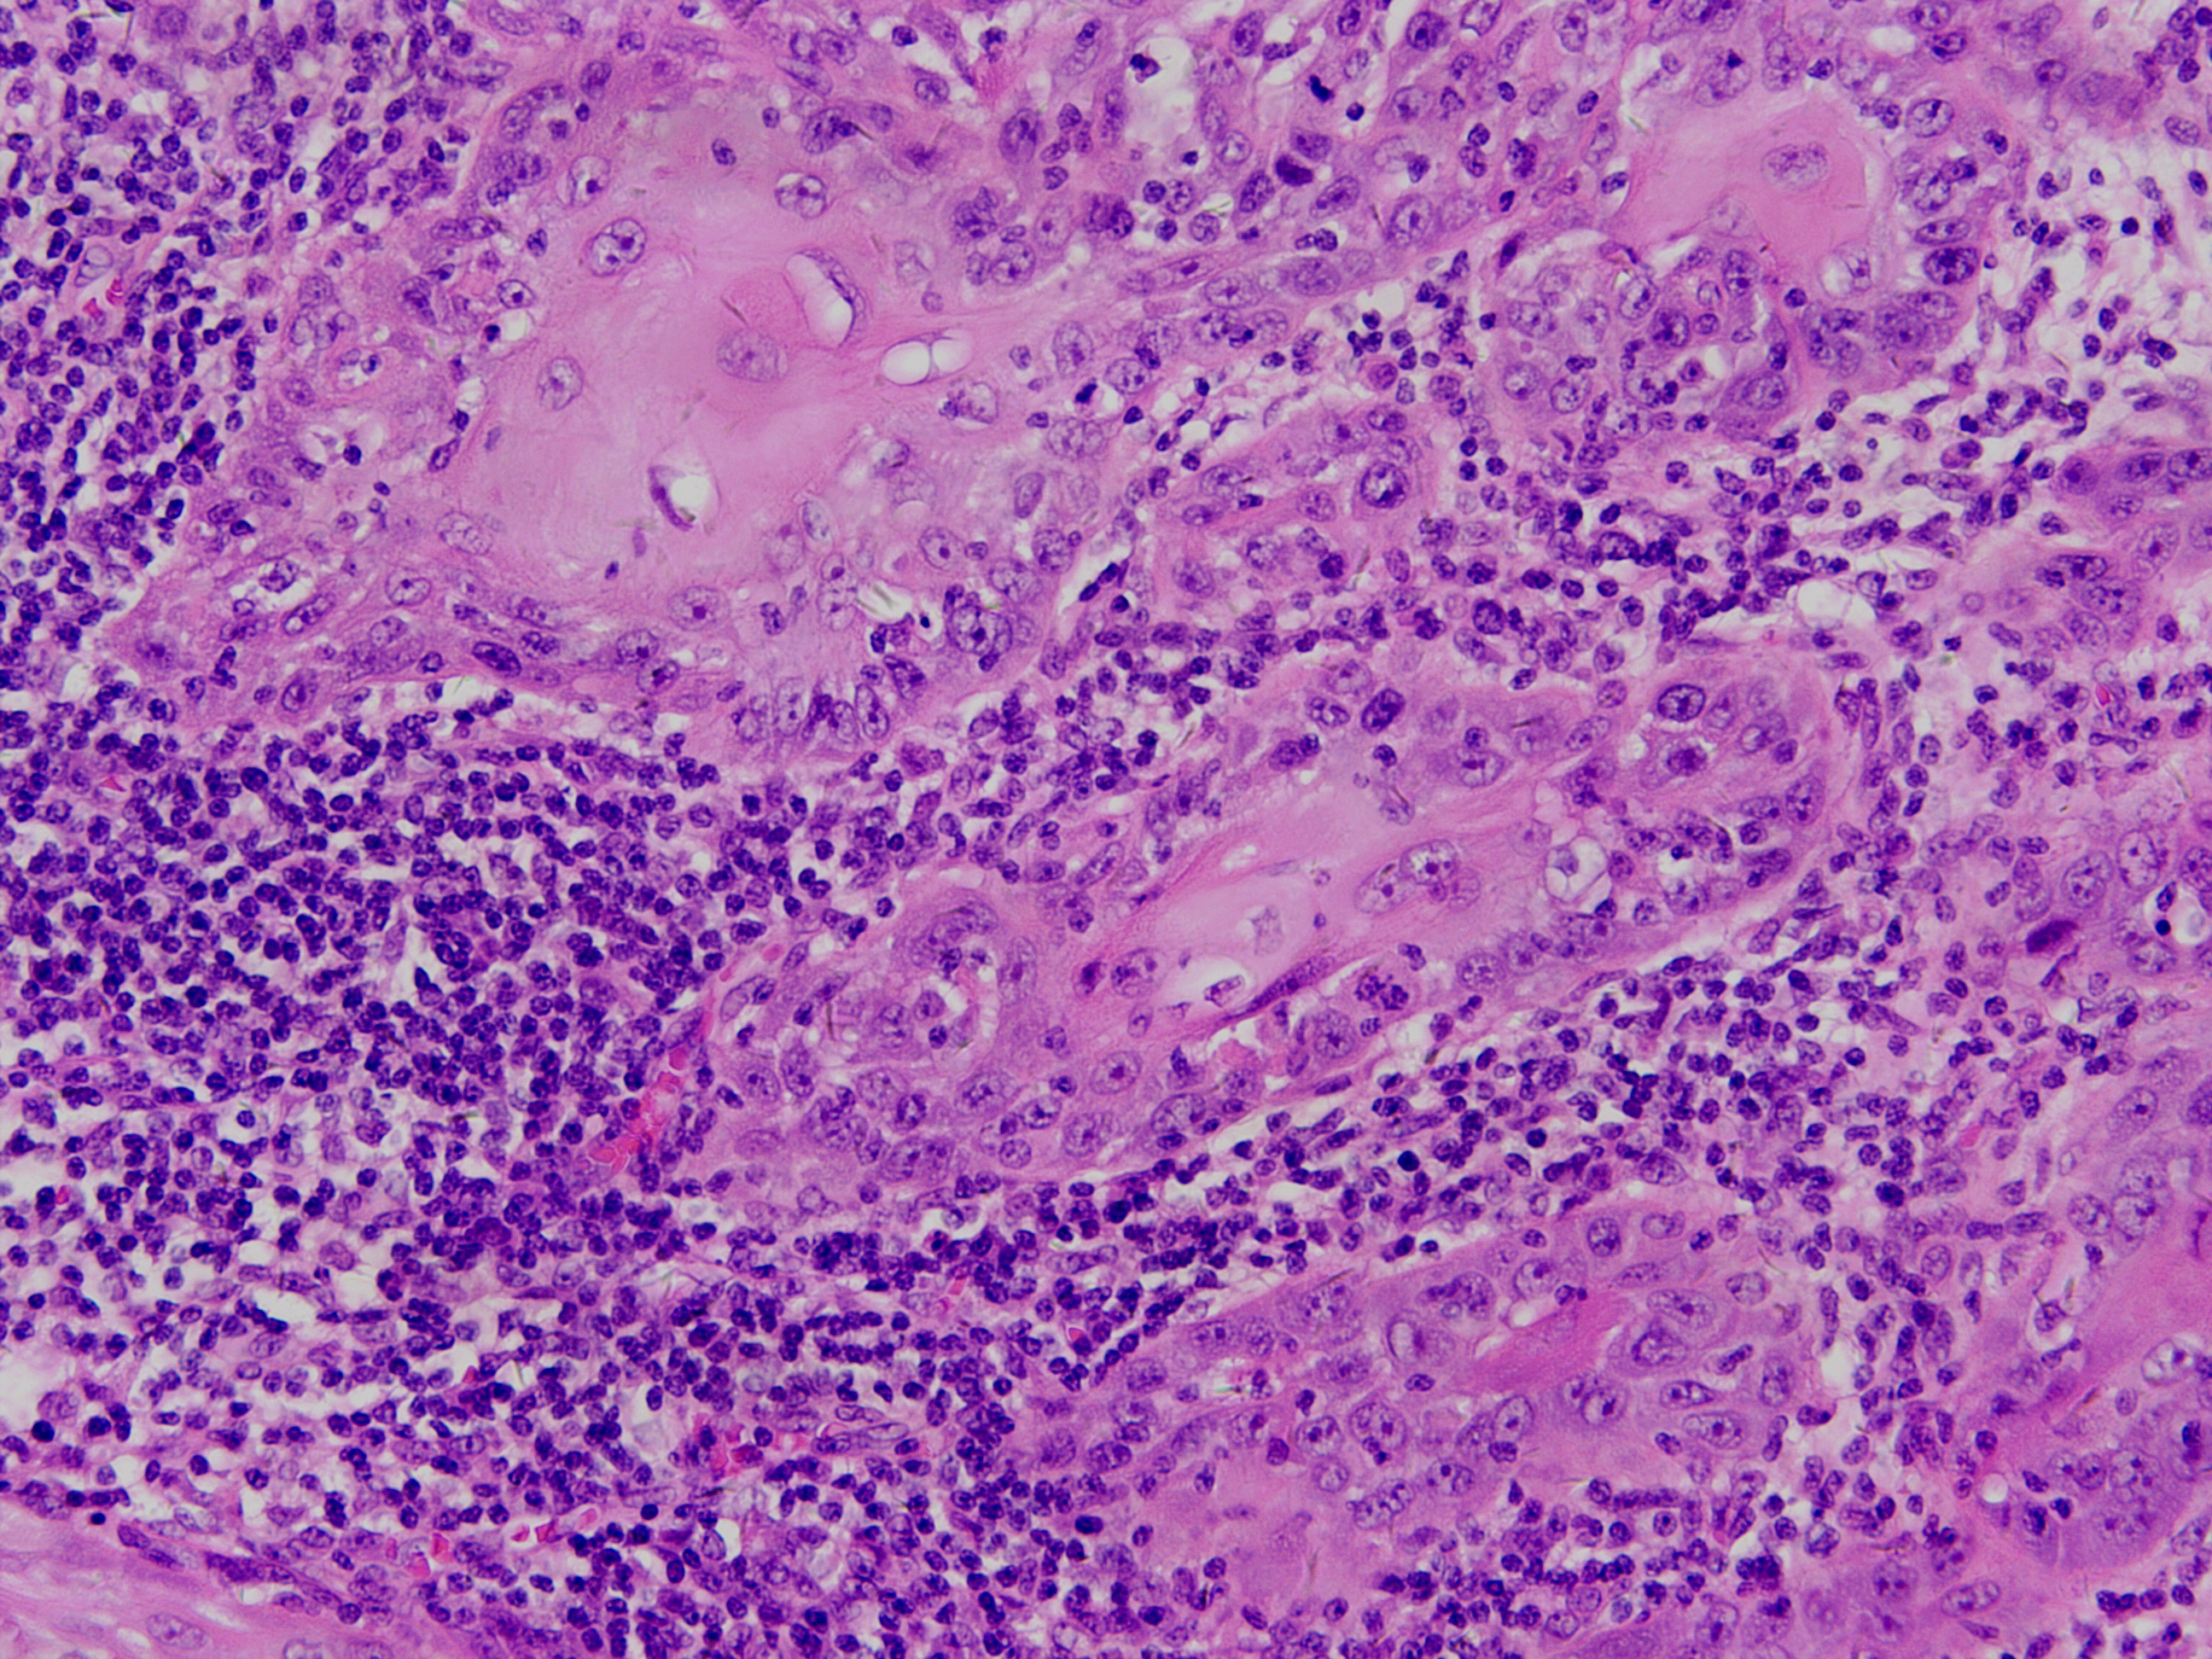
Above: ×200.
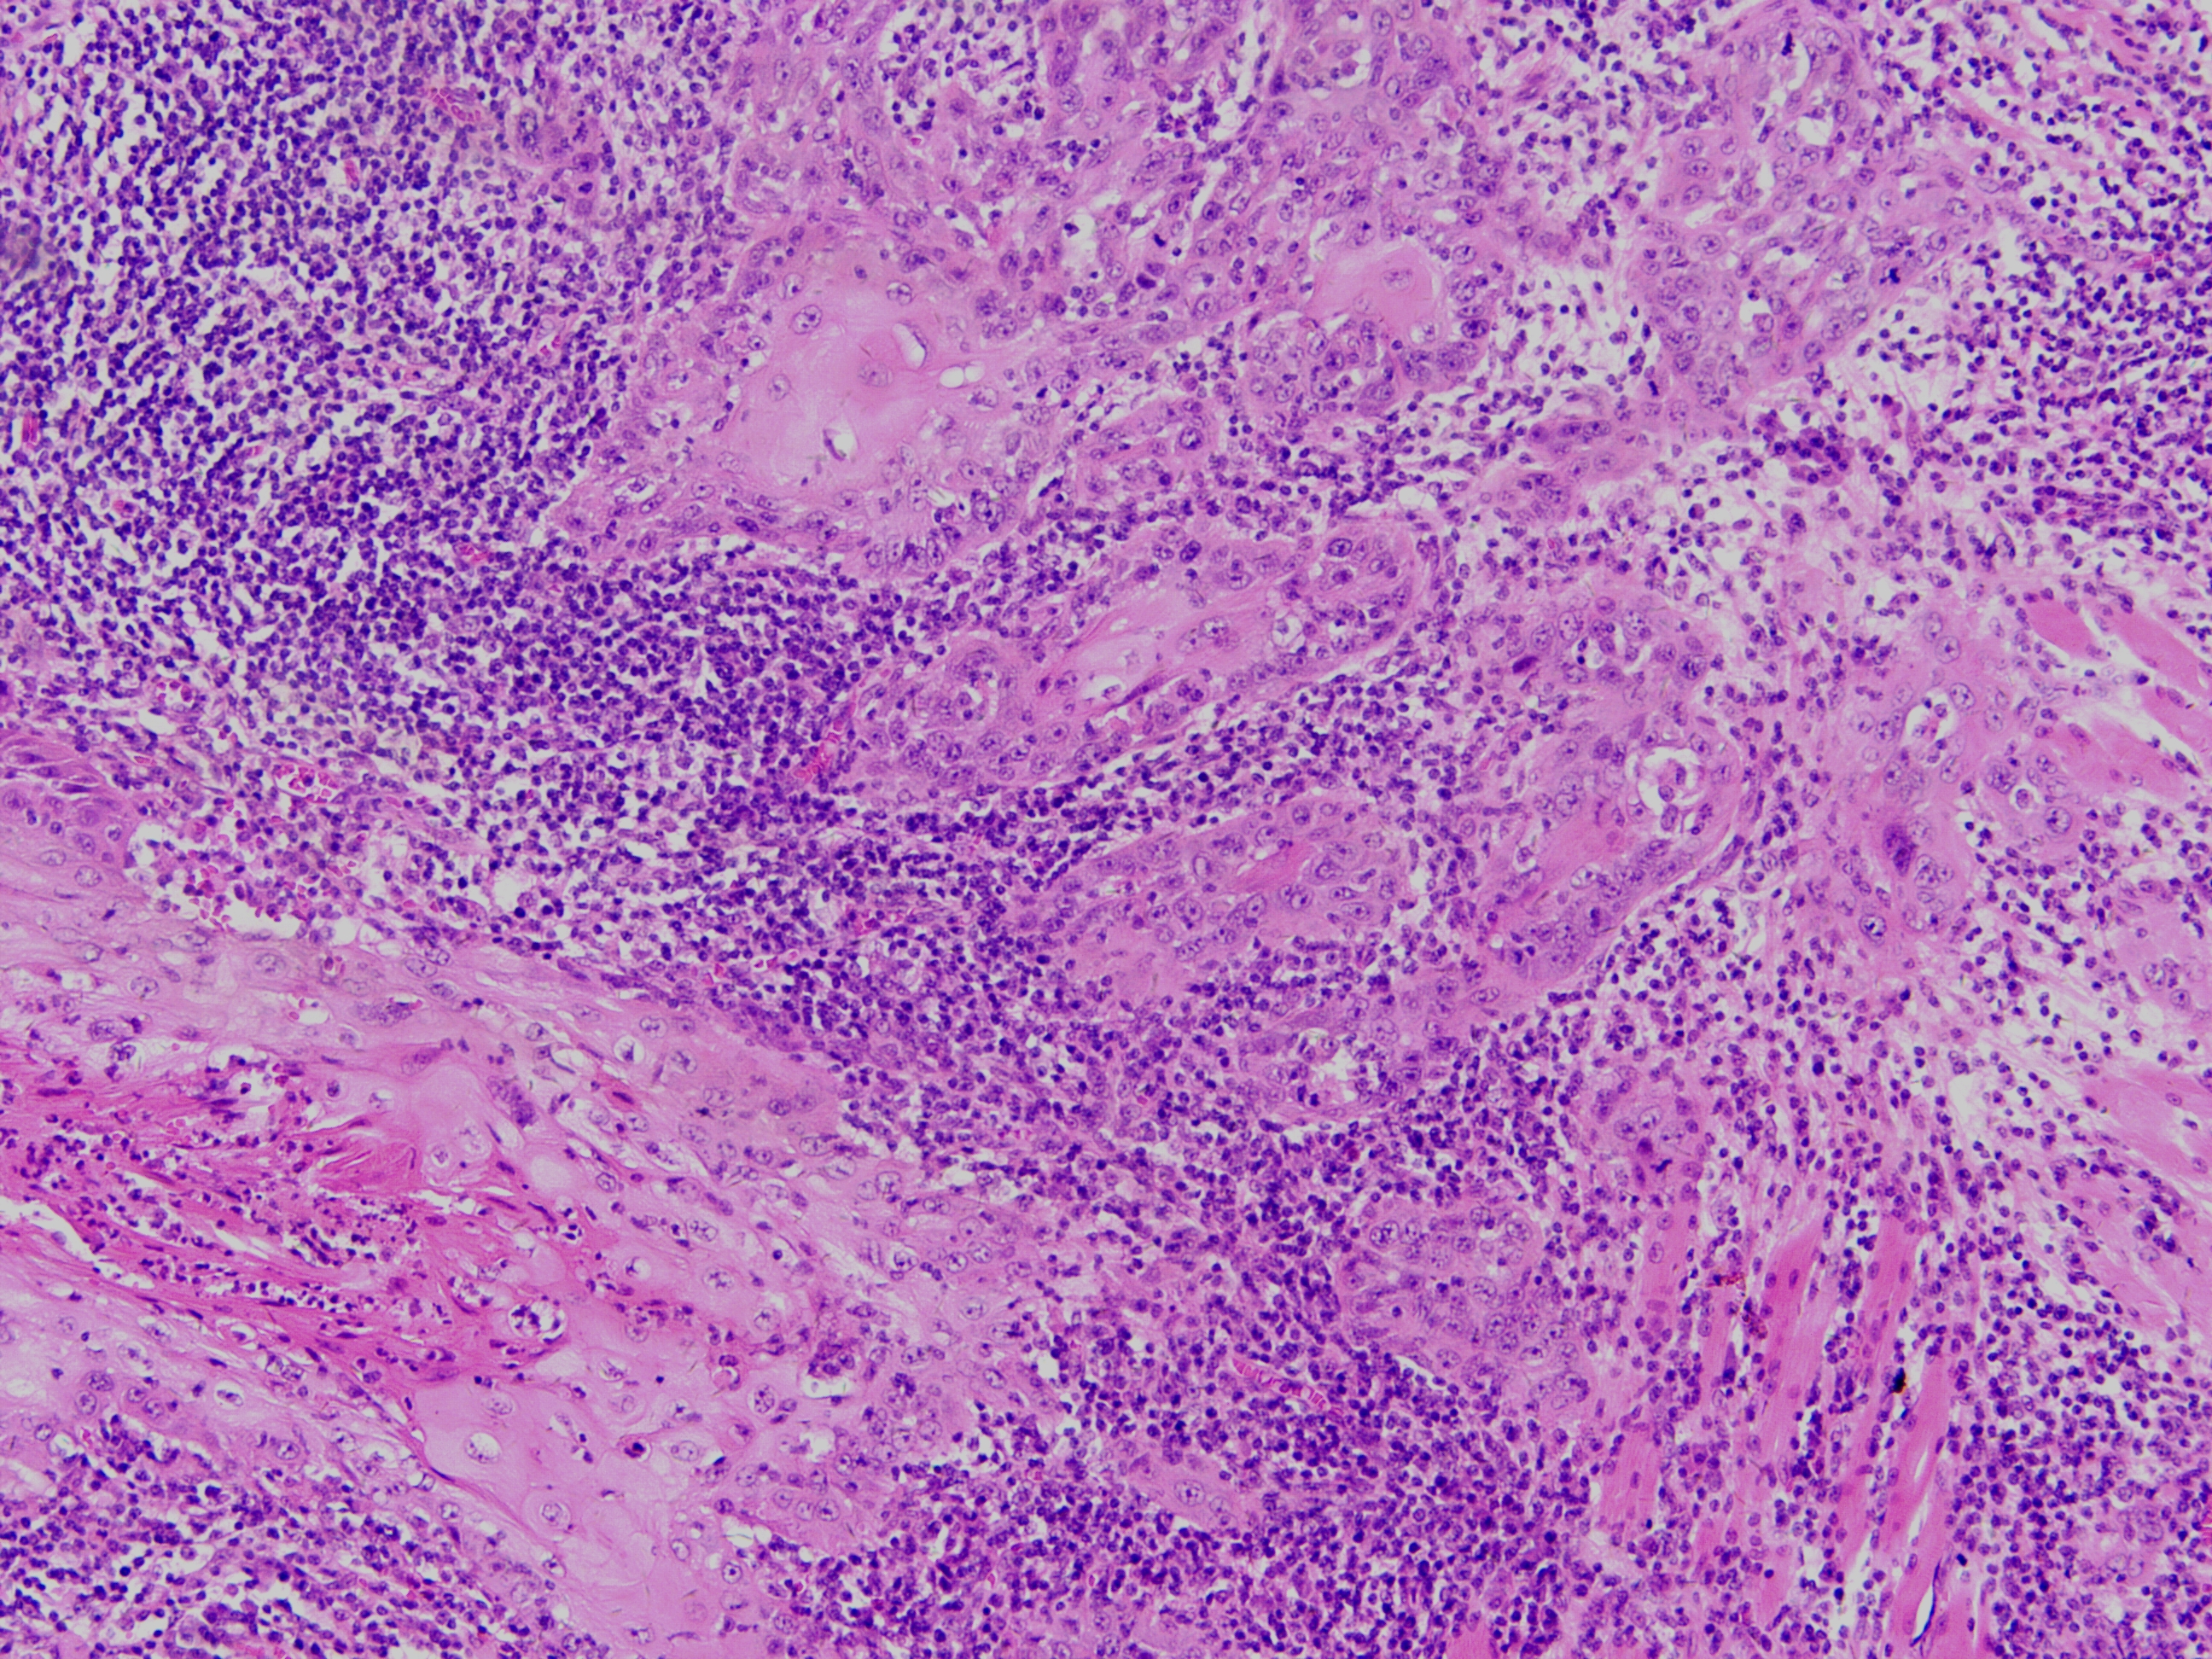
Above: ×100.
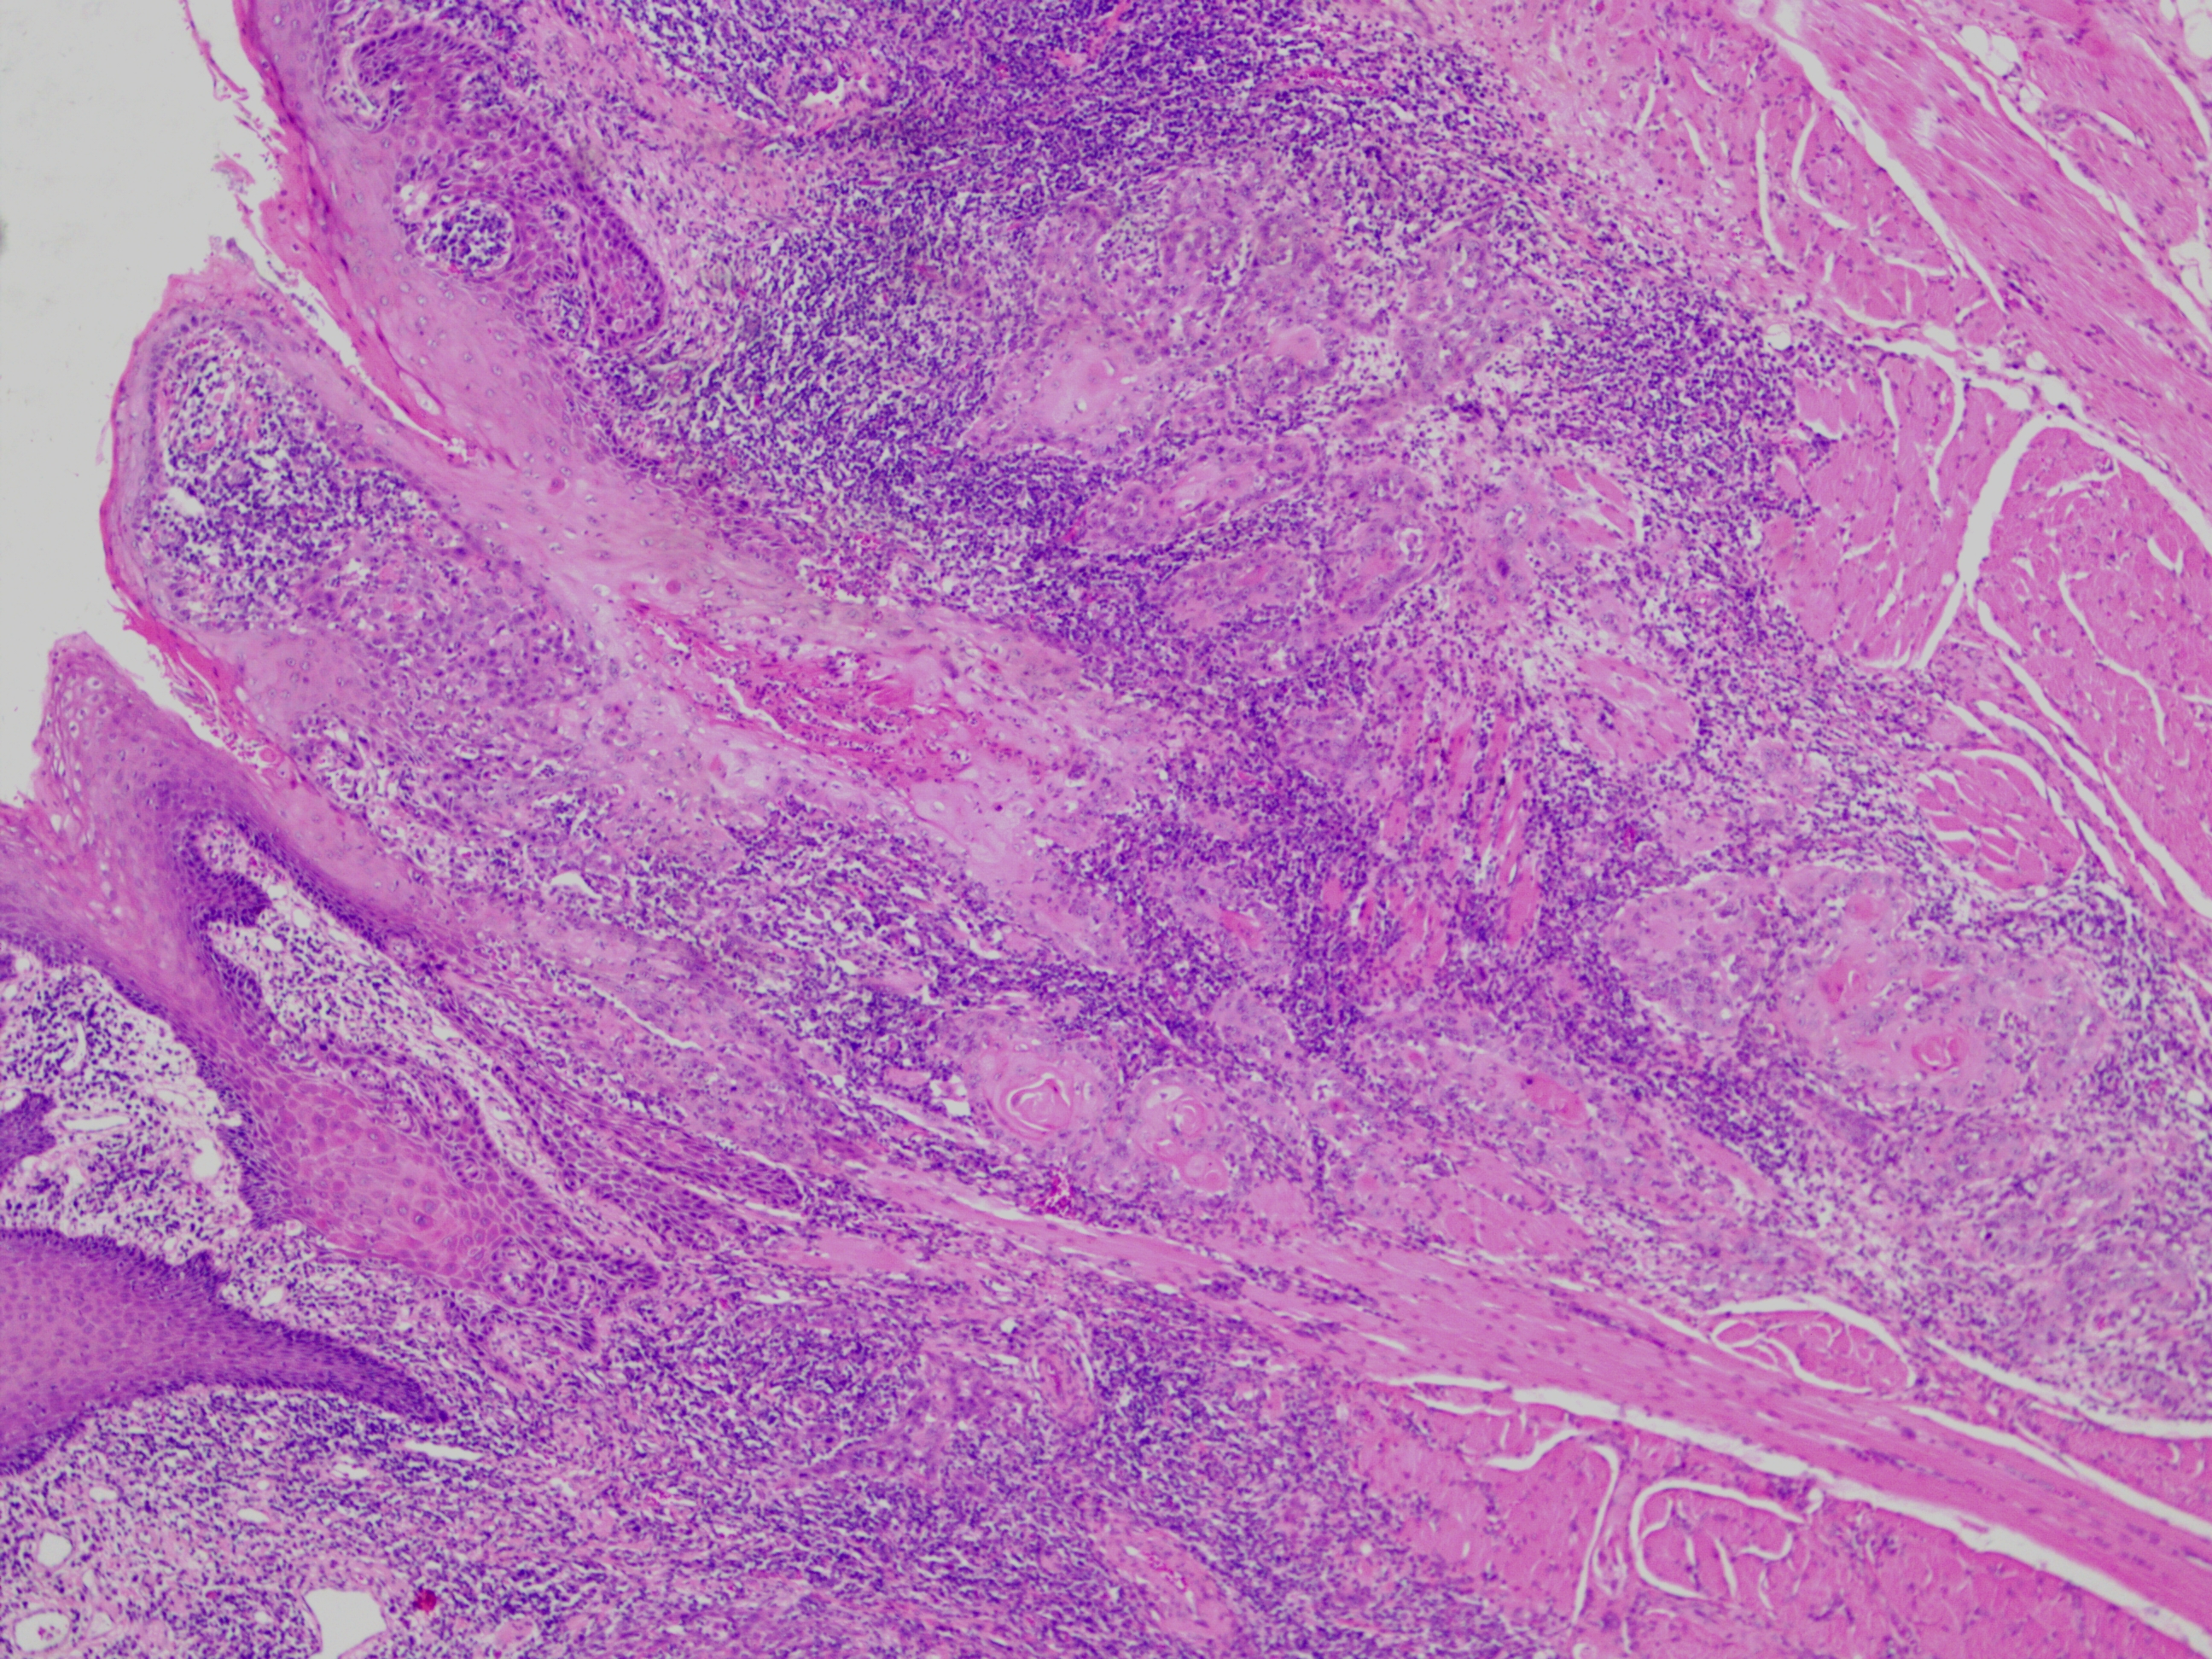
Above: ×40.
H&E section from the tongue showing the tumor.
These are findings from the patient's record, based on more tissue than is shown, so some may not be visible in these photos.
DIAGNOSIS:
Oral squamous cell carcinoma, moderately differentiated.
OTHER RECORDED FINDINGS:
The record does not list intravascular tumor emboli, perineural invasion (PNI) or regional lymph node metastasis. The surgical margin was clear of tumor.